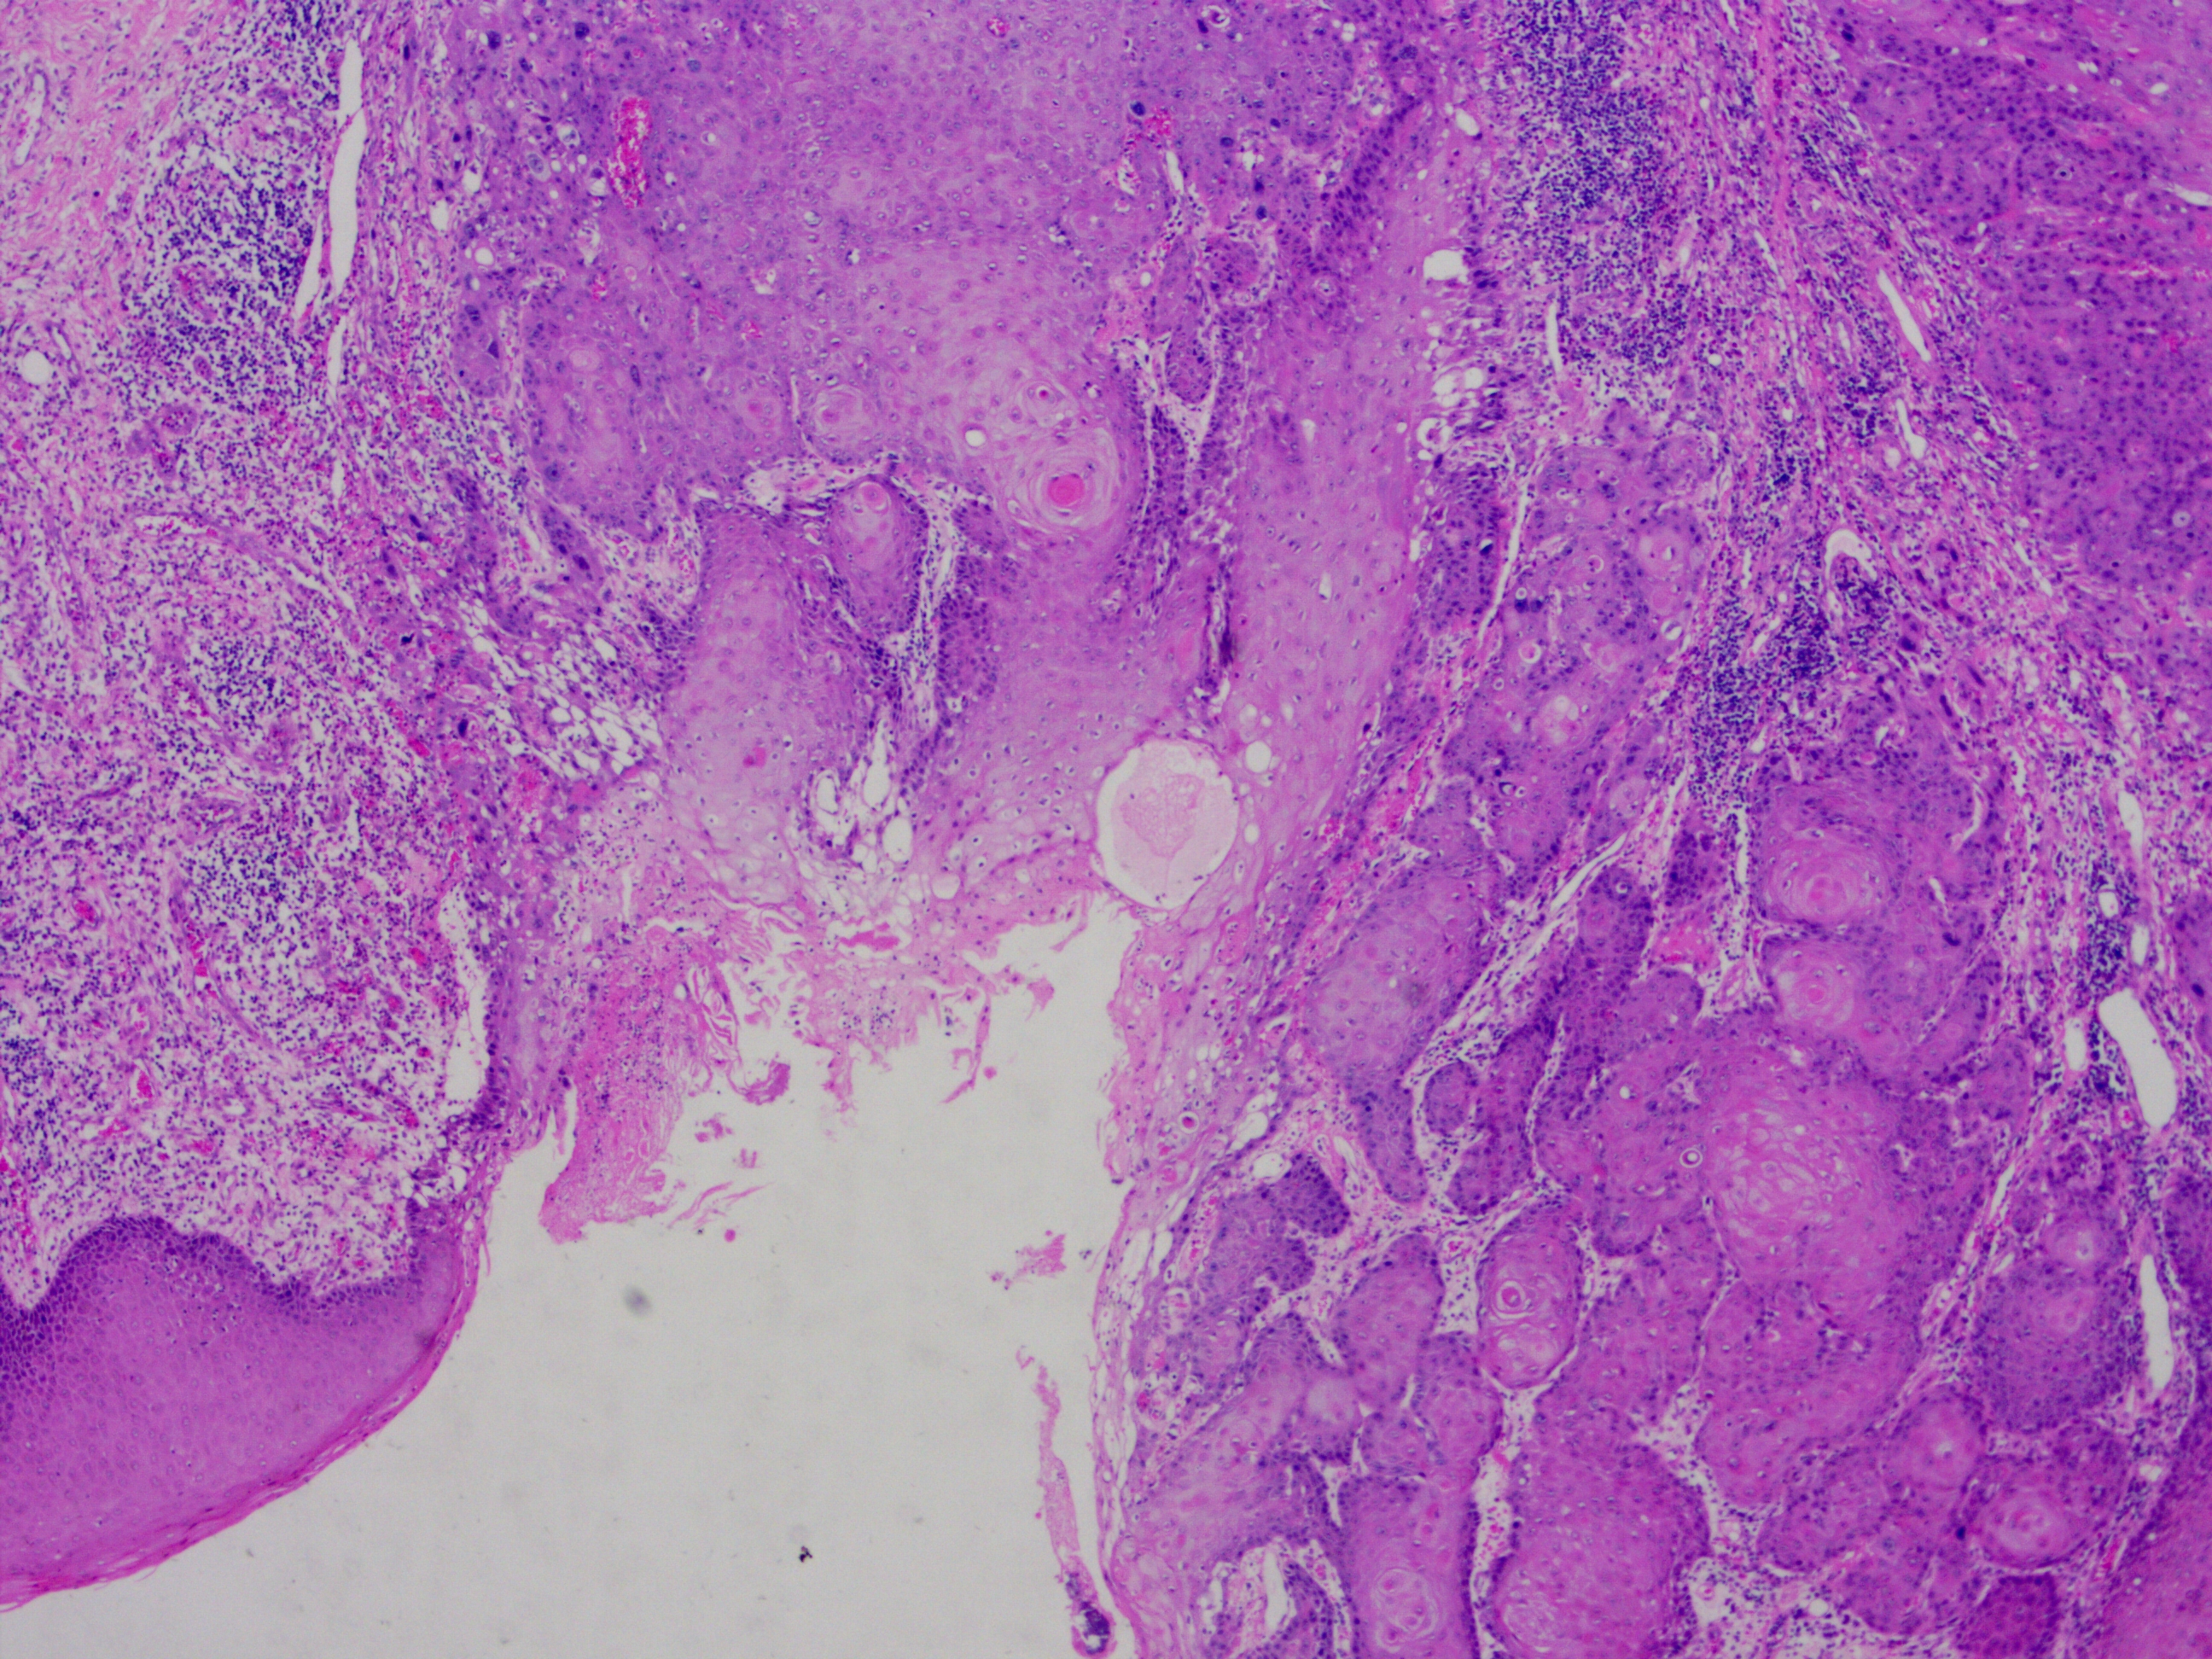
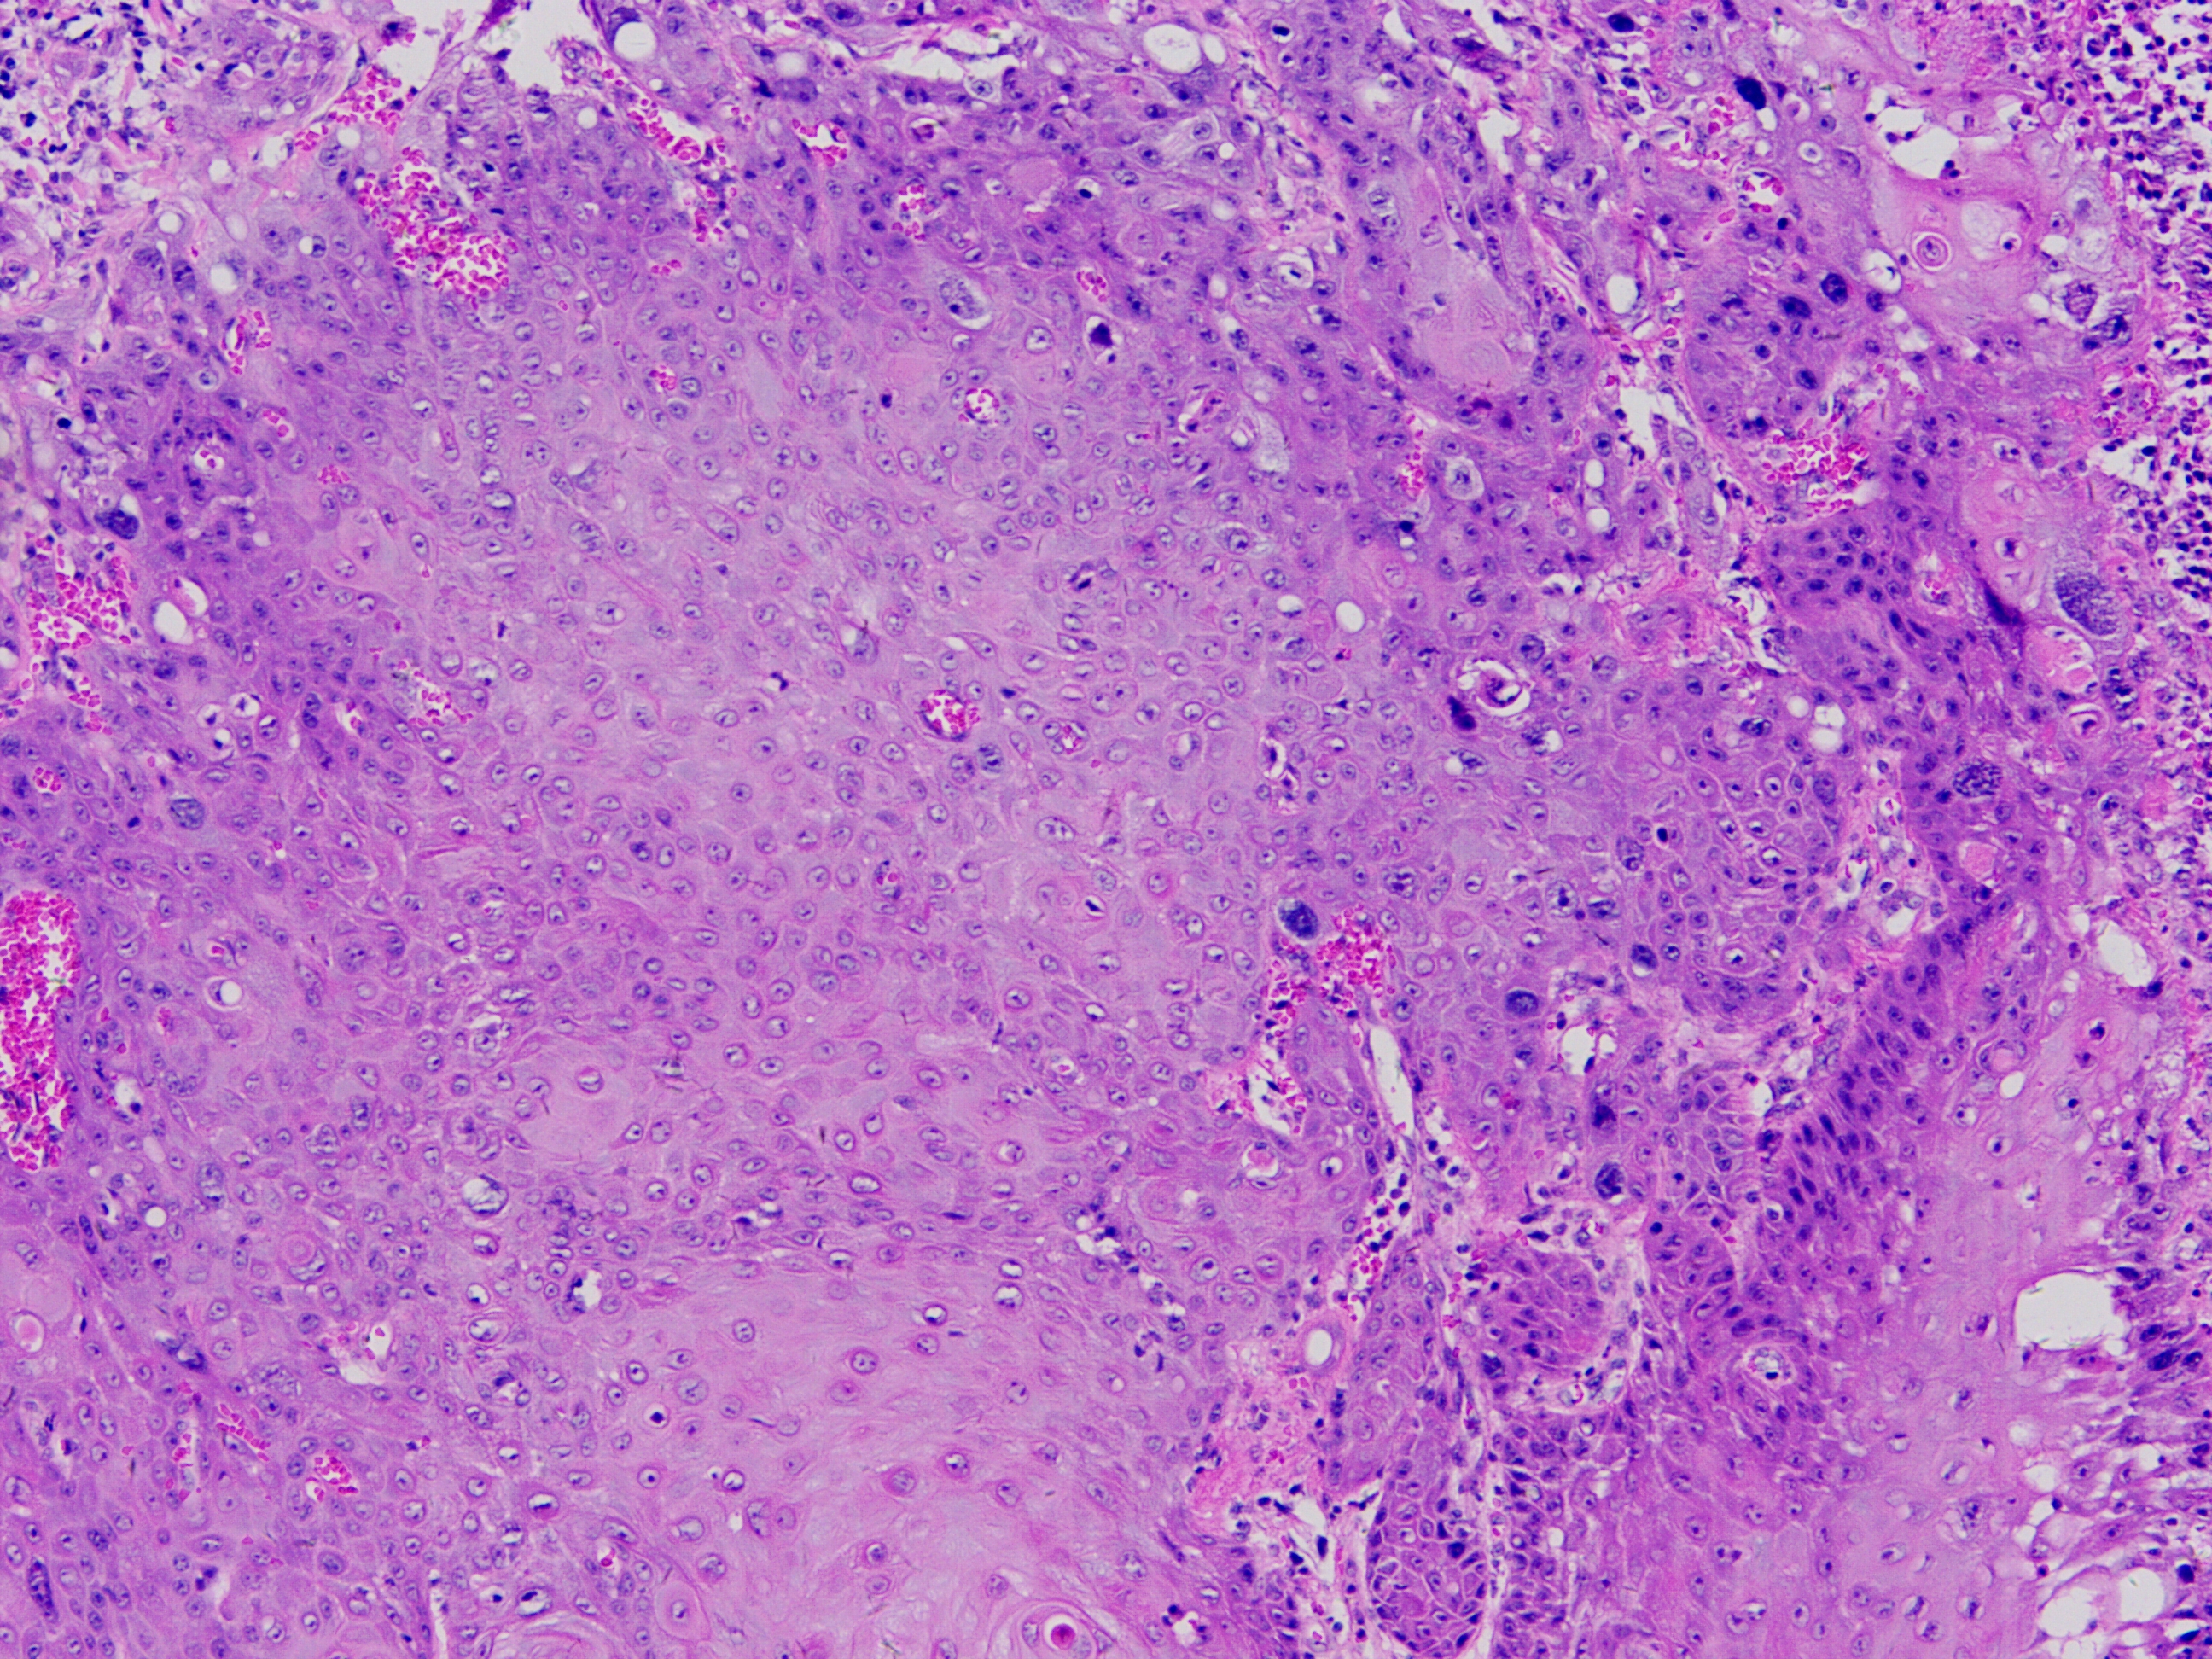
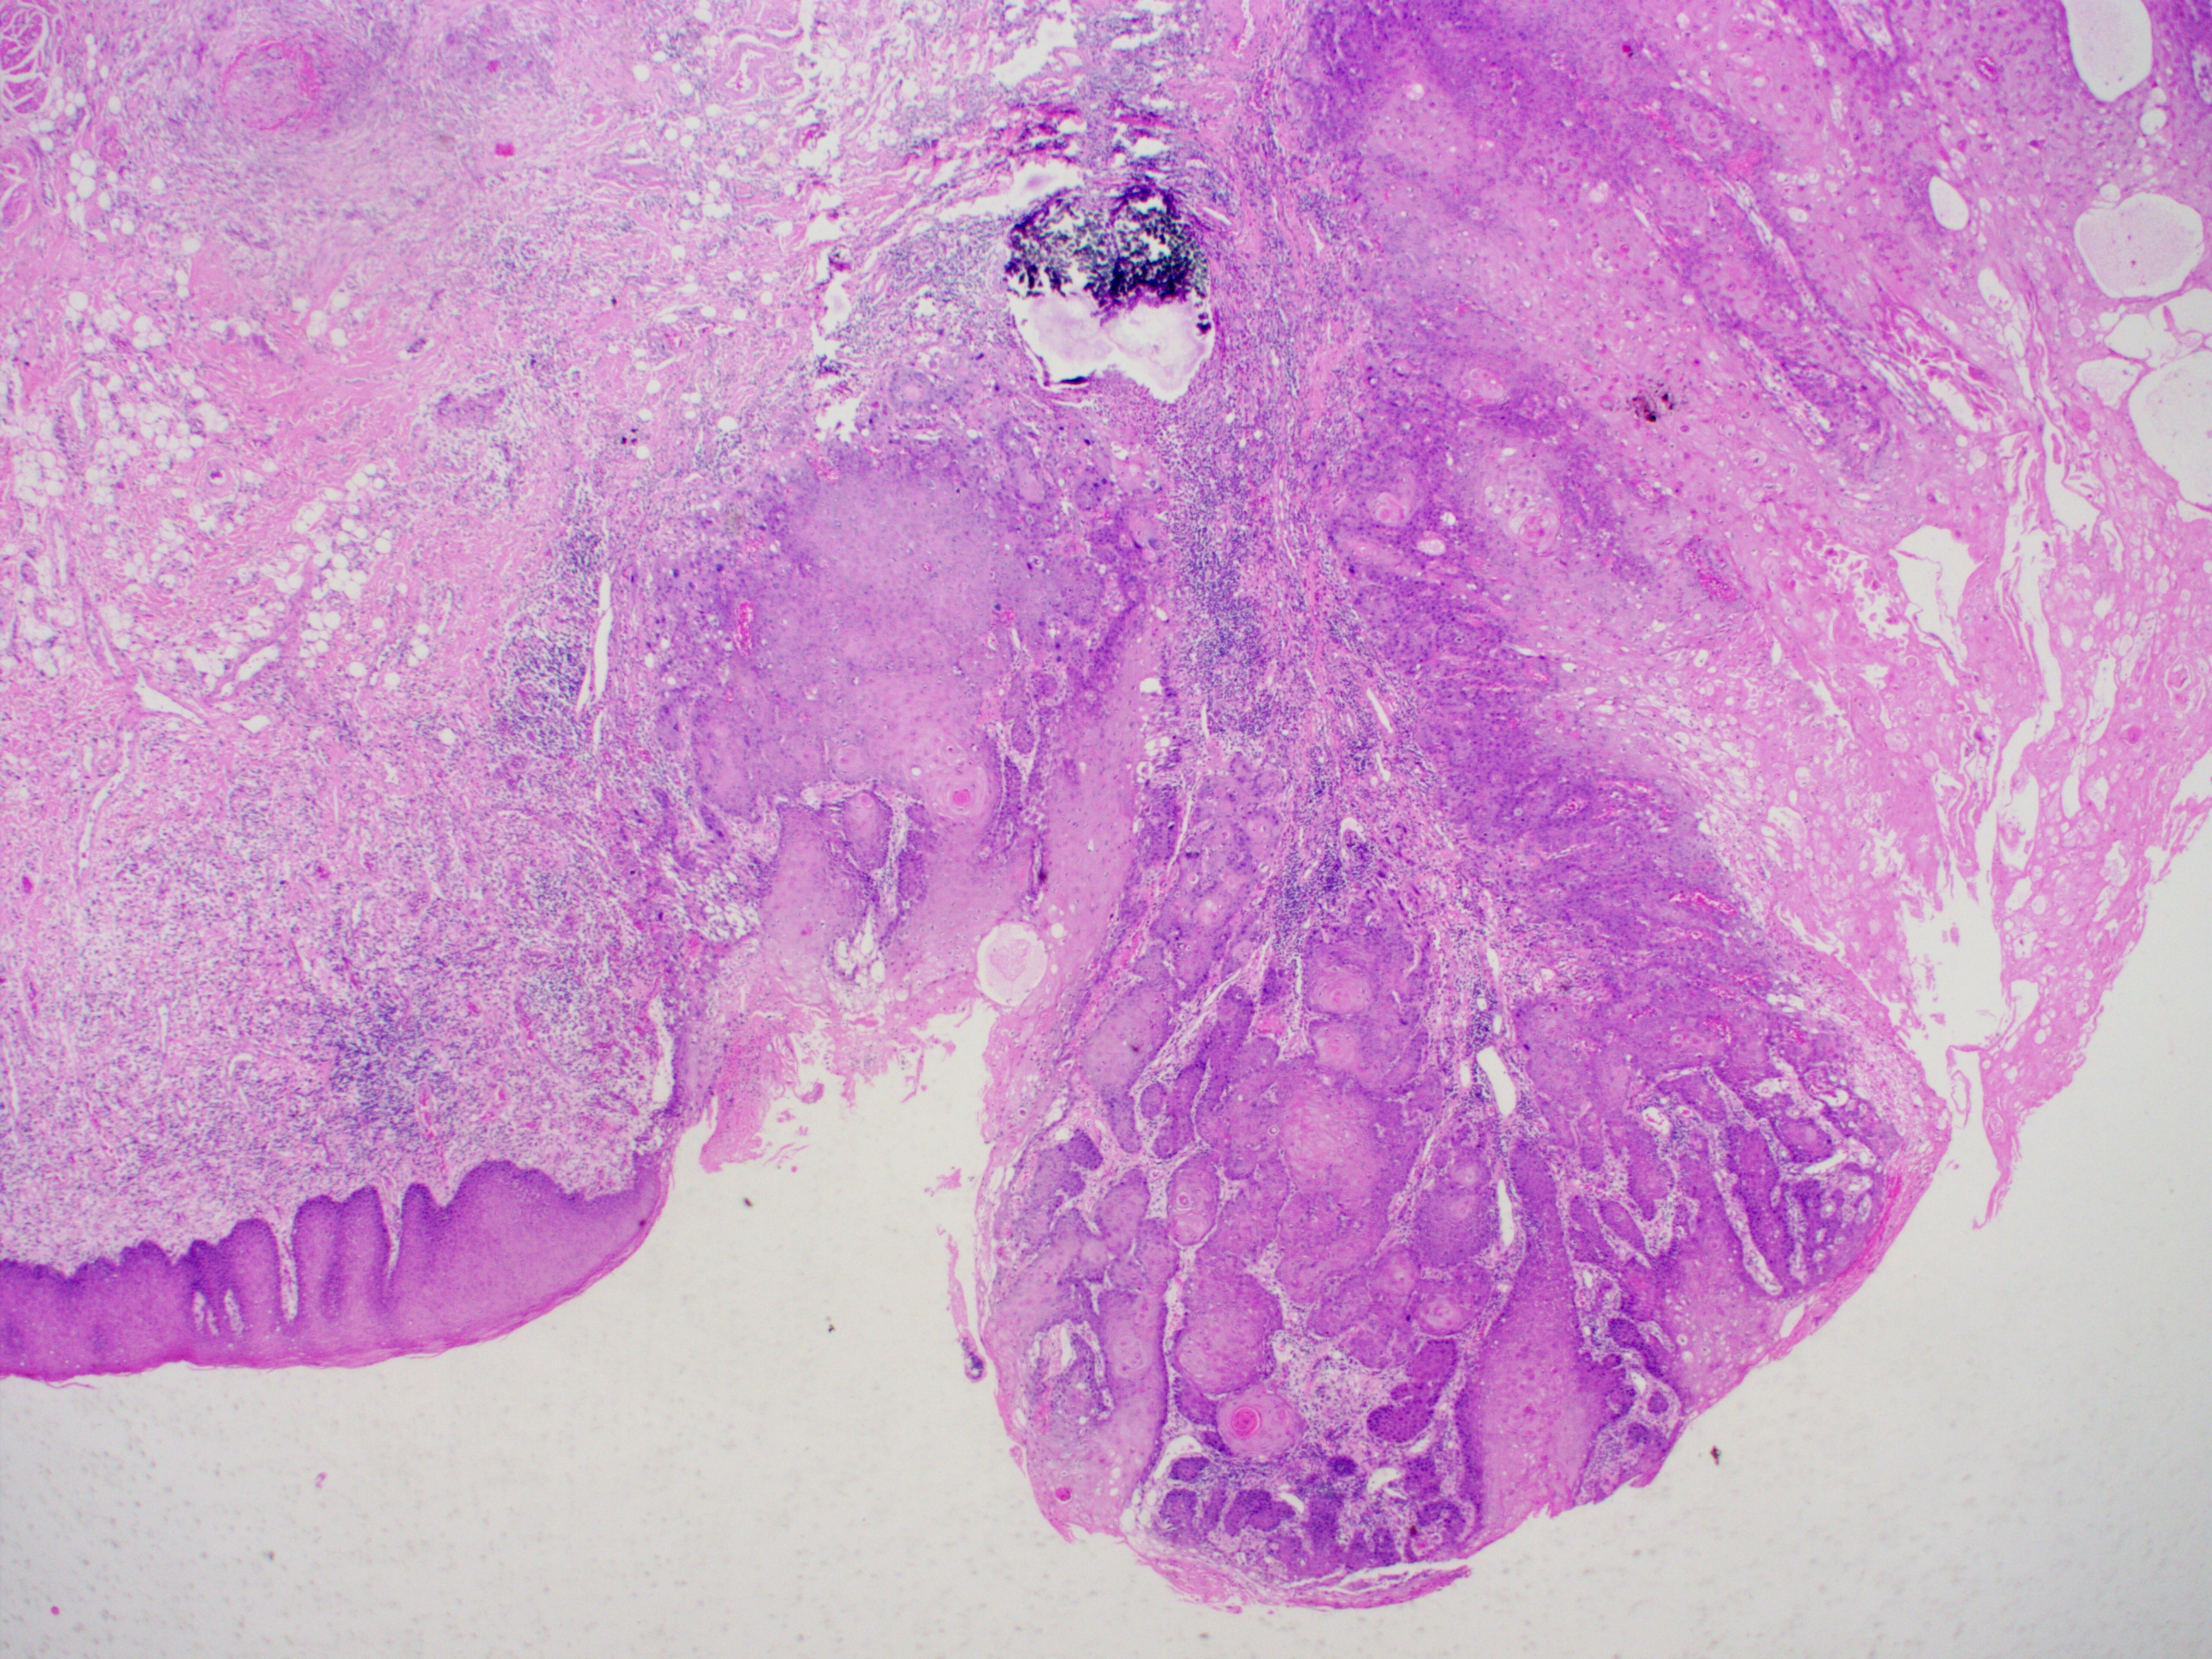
Three microscope photos using 4x, 10x and 2x objectives, in that order: a lesion removed from the buccal mucosa, stained with H&E, showing the tumor.
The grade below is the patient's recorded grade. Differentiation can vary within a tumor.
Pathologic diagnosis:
Well differentiated oral squamous cell carcinoma.